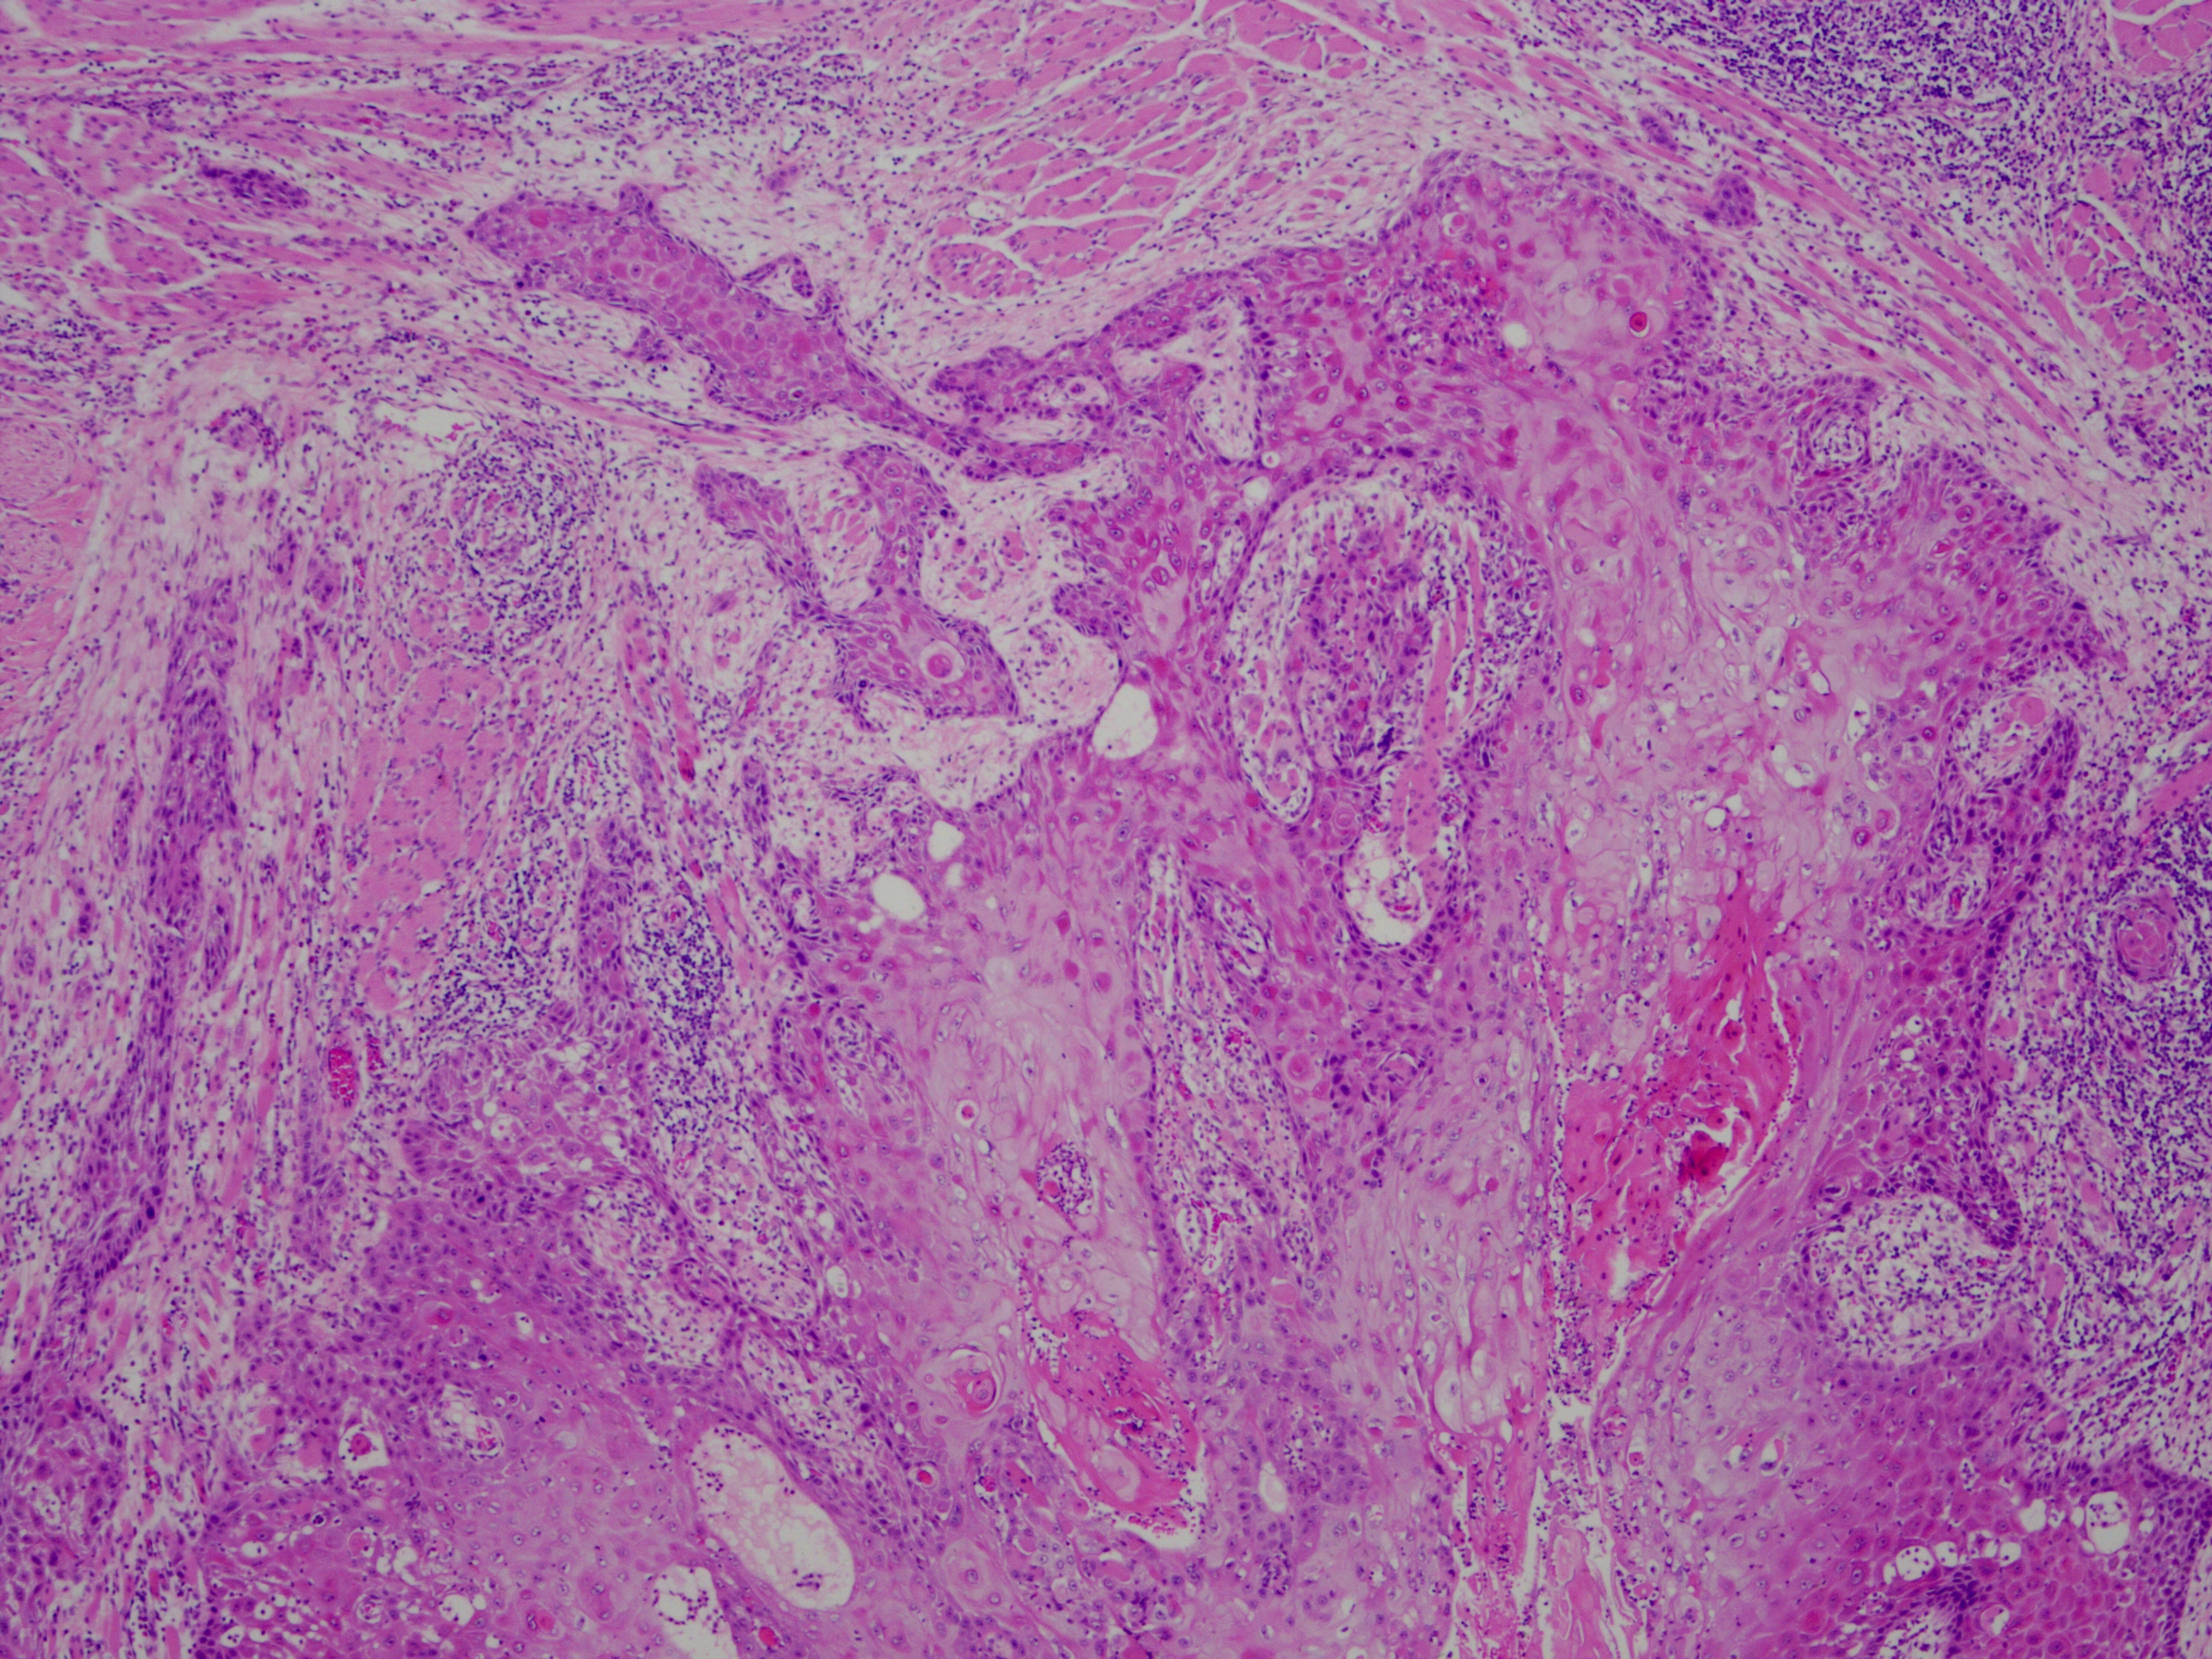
Figure 1. H&E, original magnification x40.
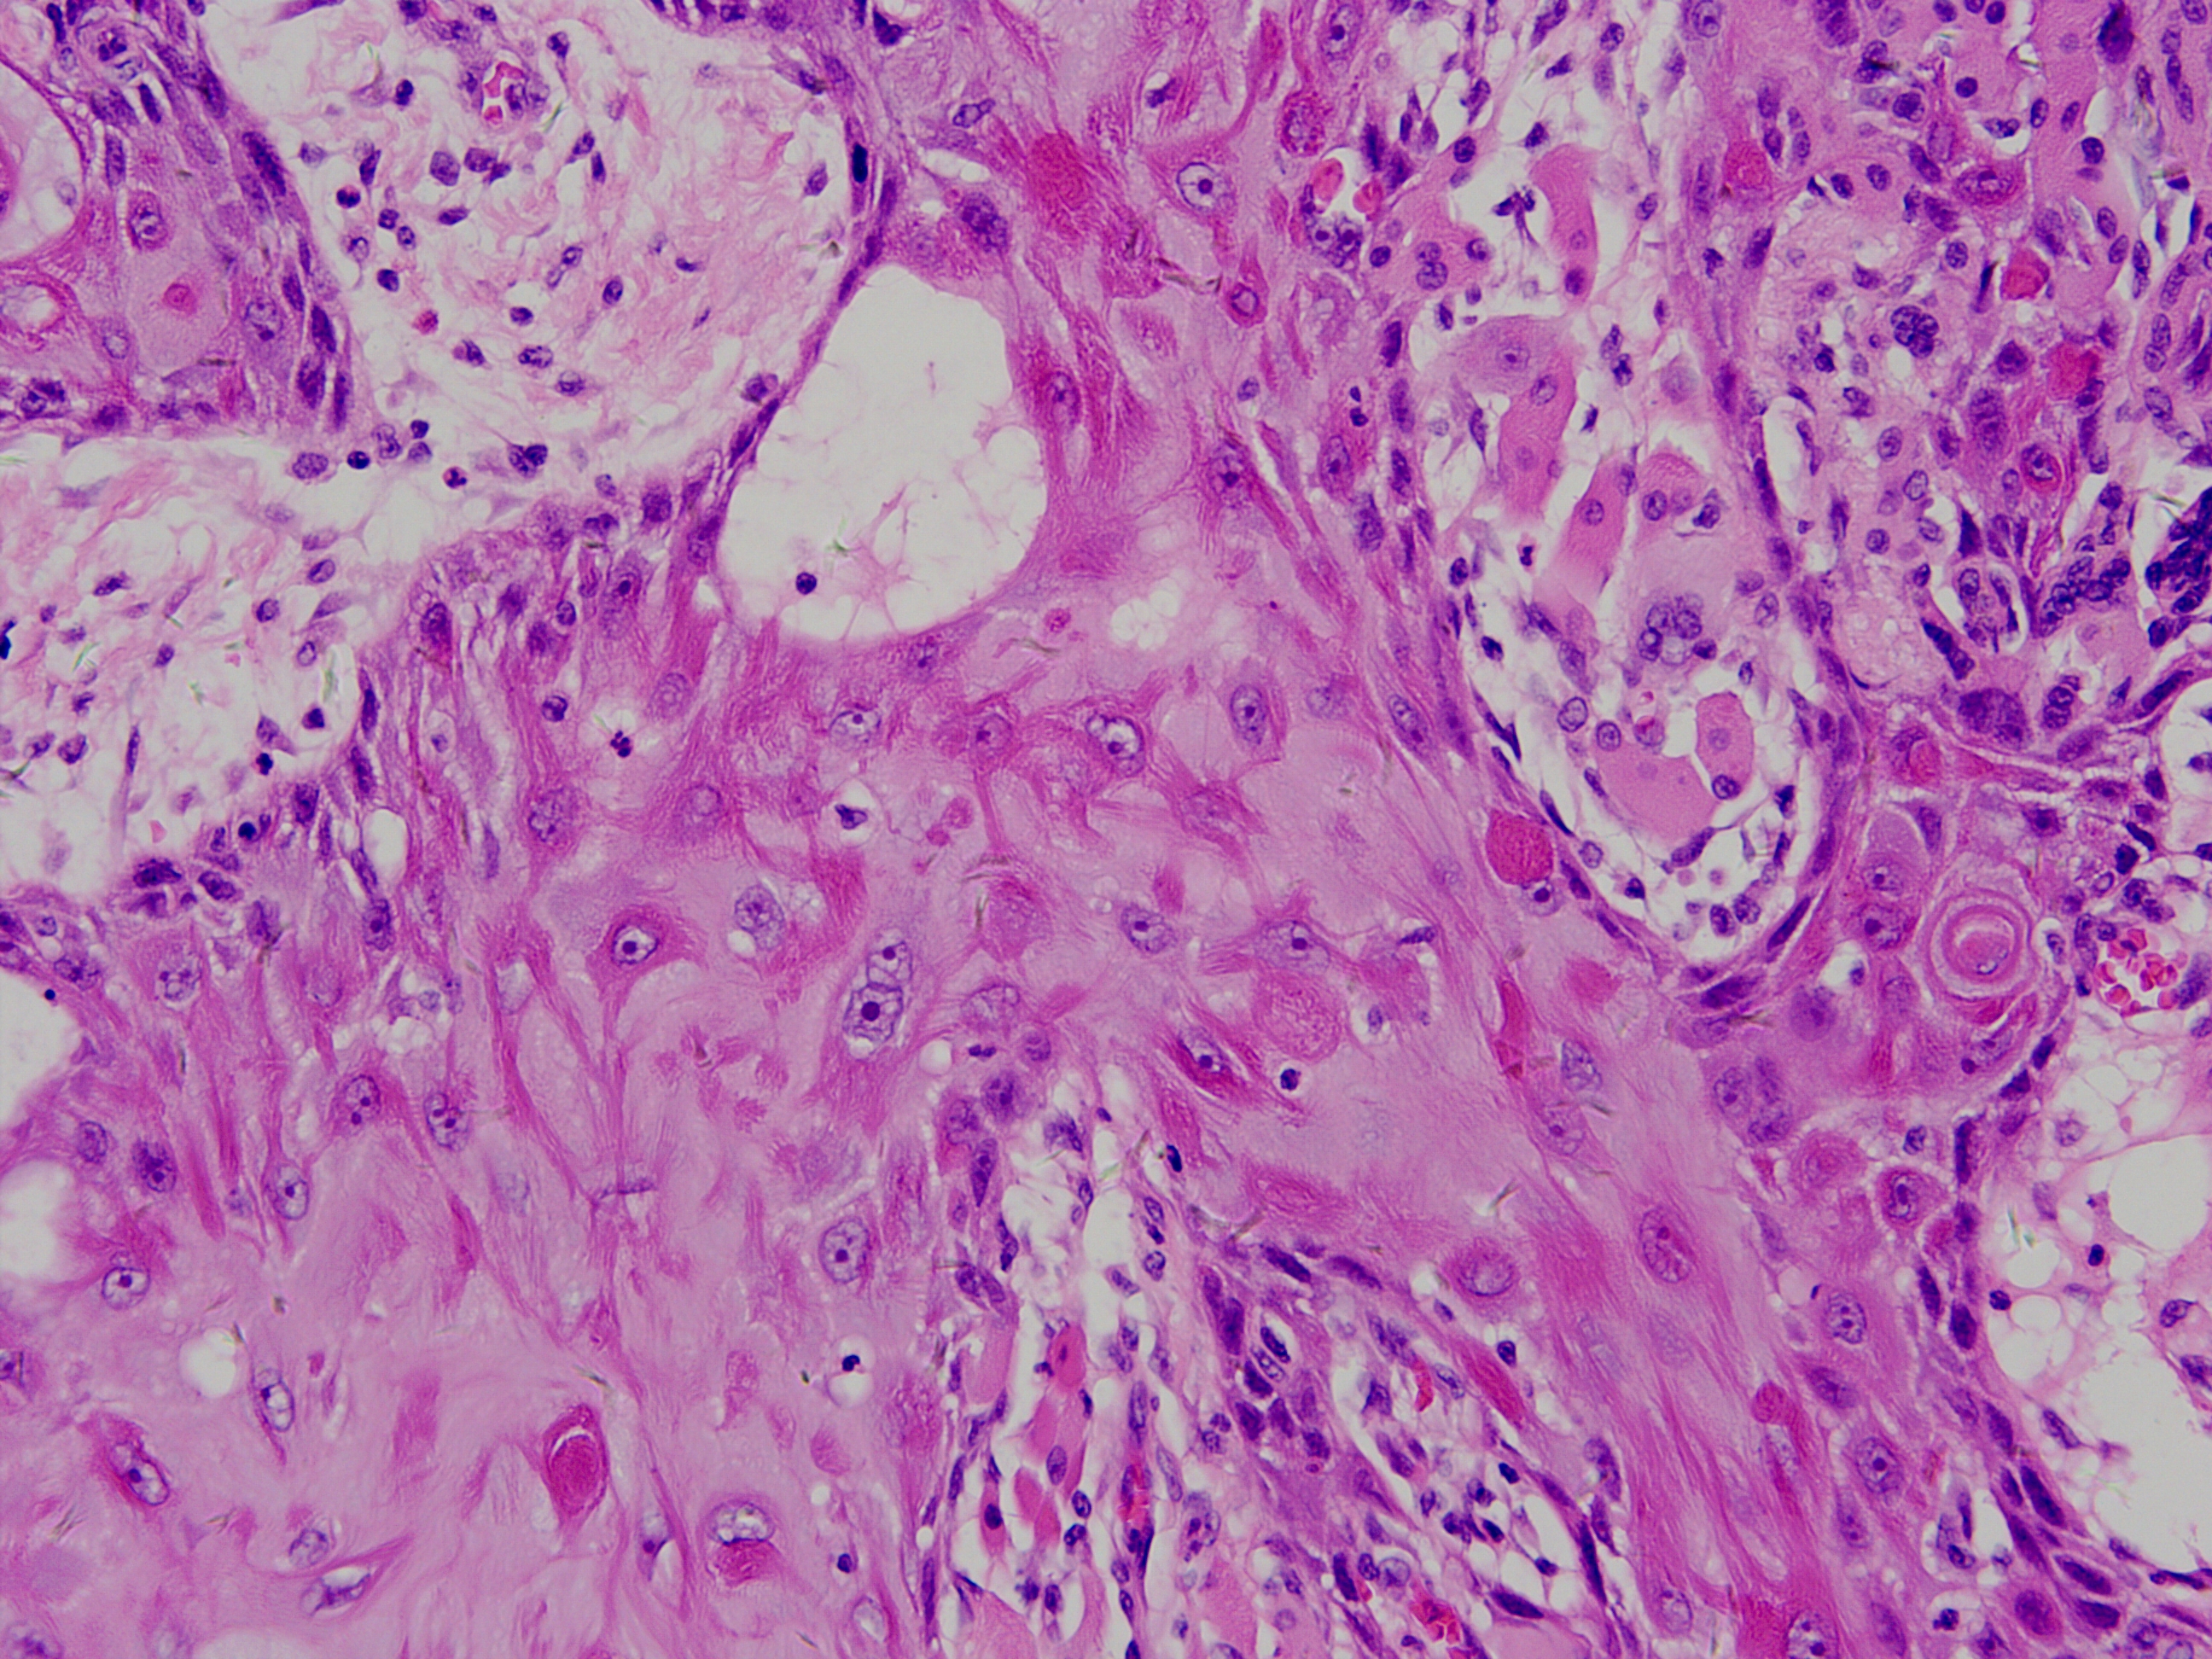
Figure 2. H&E, original magnification x200.
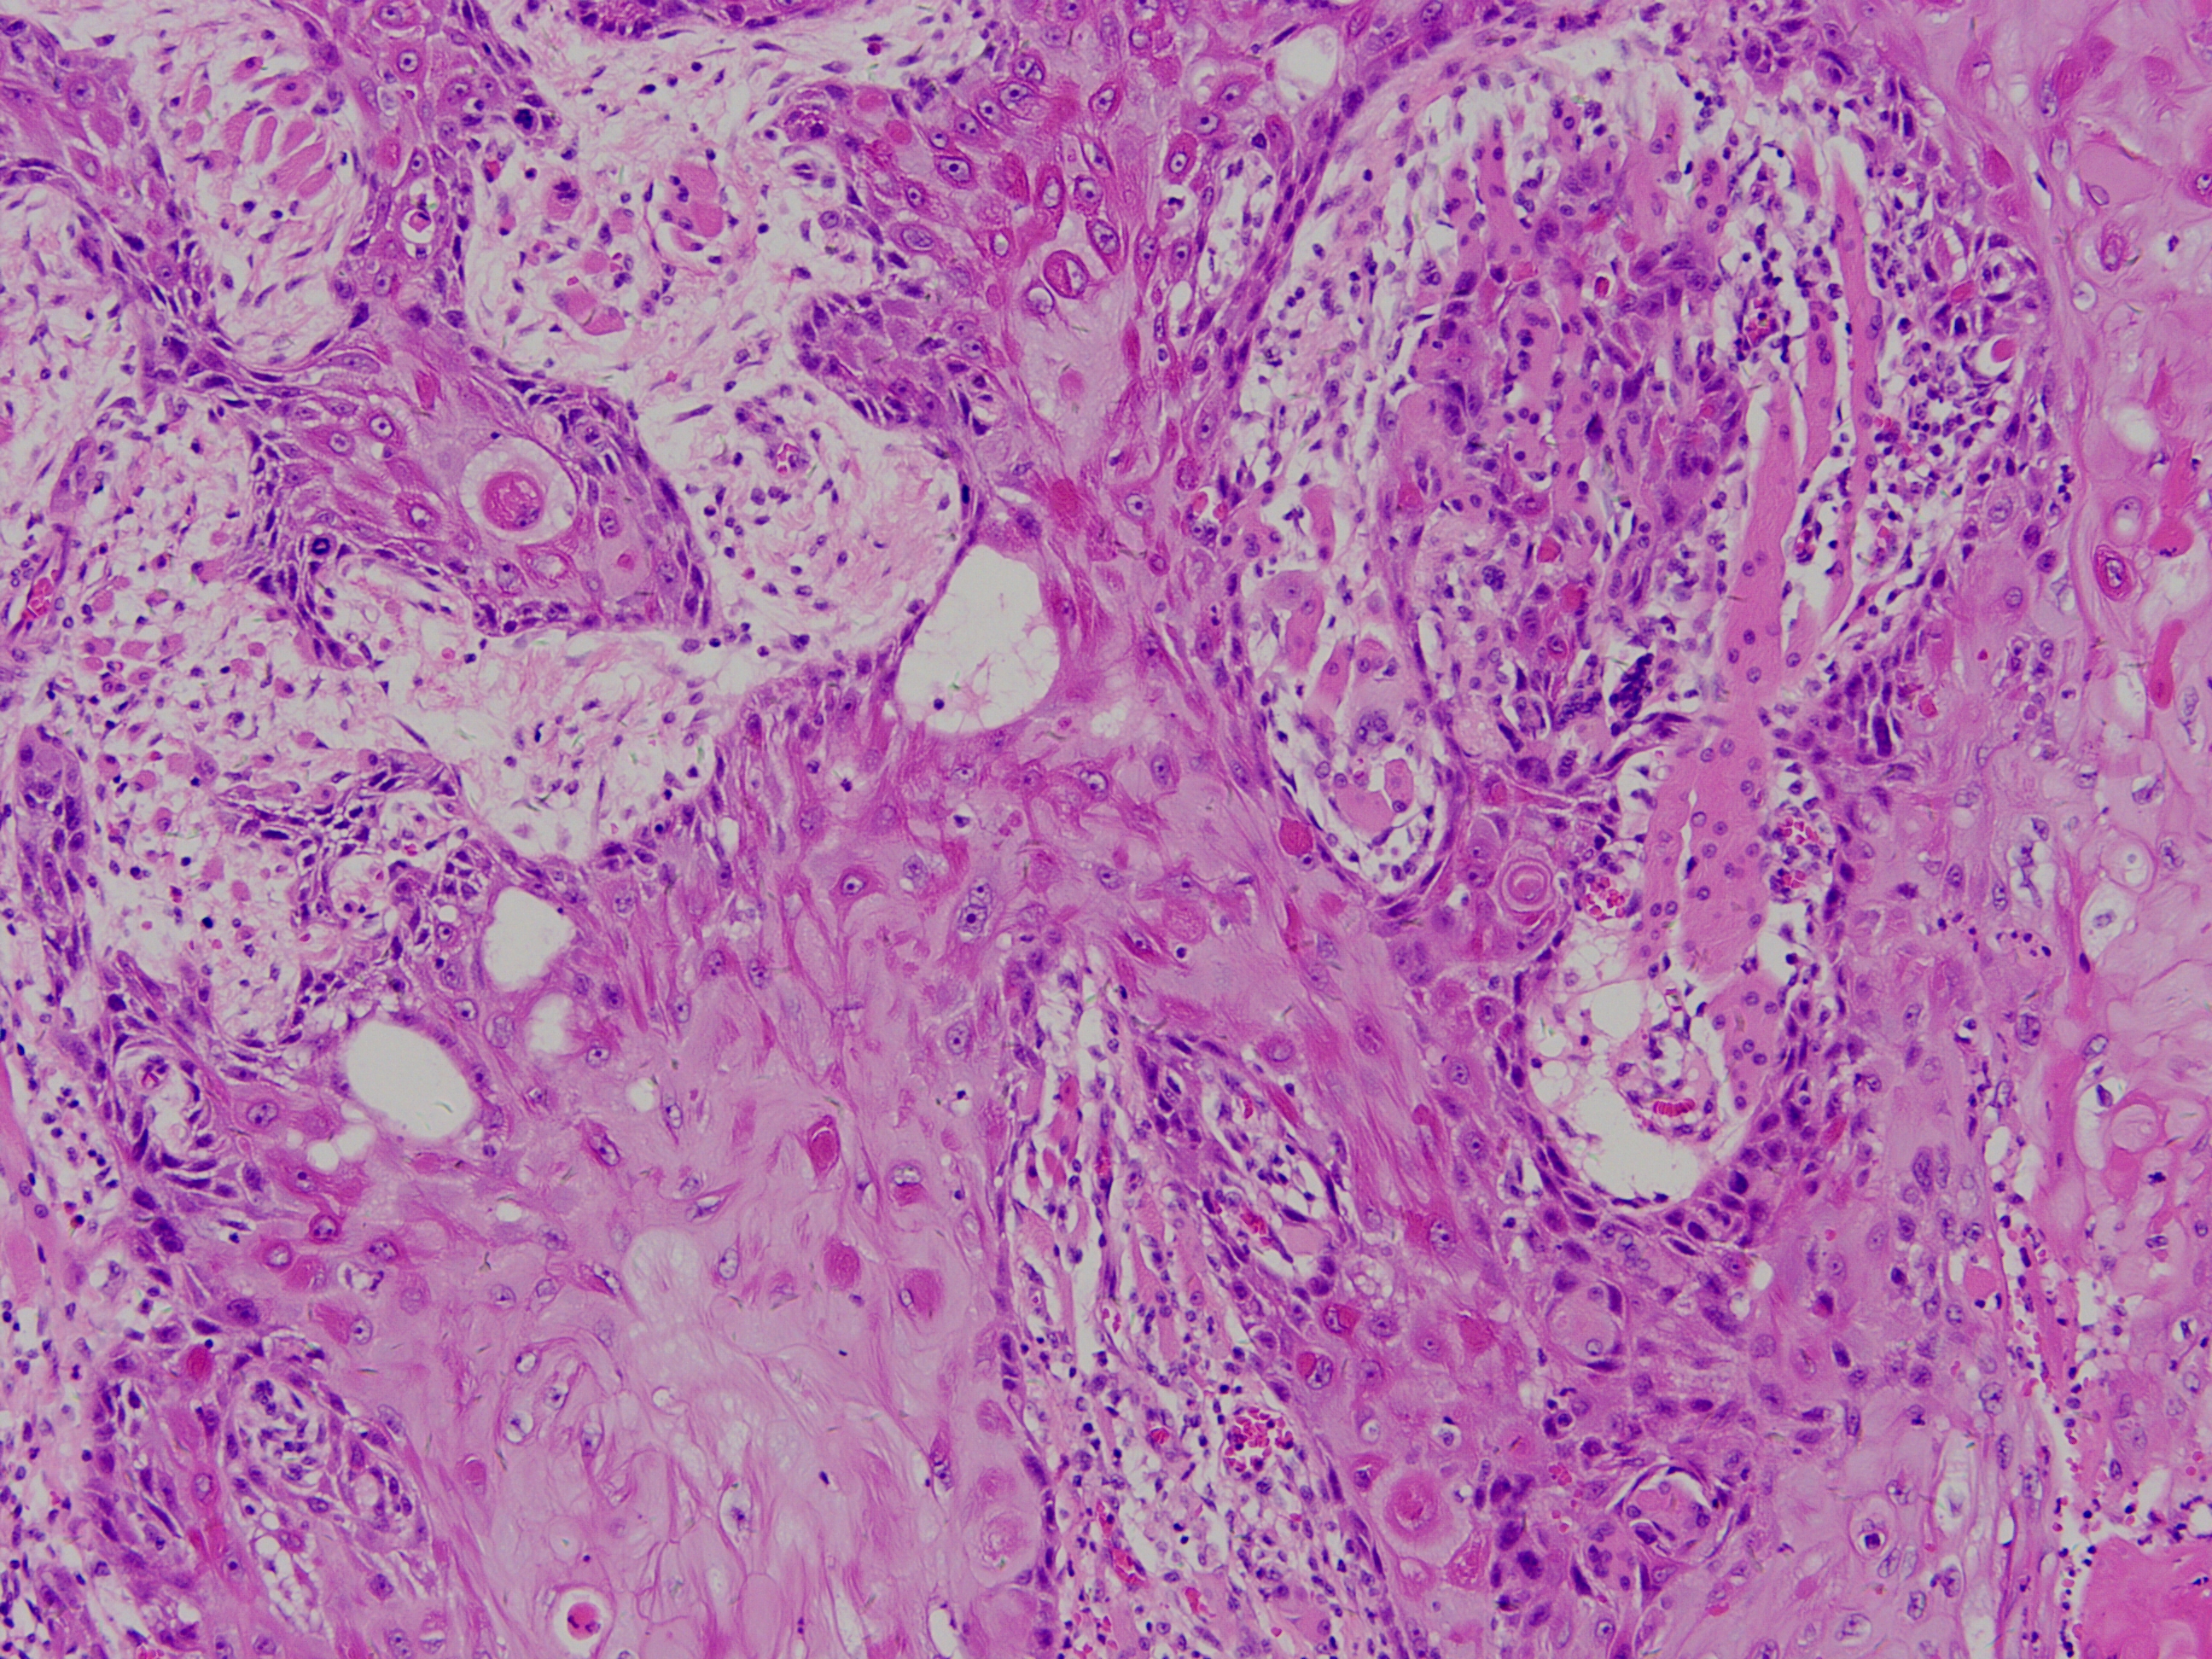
Figure 3. H&E, original magnification x100.
Paraffin section from the tongue, H&E: three views of one area from the tumor core.
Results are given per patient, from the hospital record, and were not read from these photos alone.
The diagnosis is well differentiated squamous cell carcinoma (G1). The record shows no vascular invasion, perineural invasion or lymph node metastasis. The record gives the resection margin as negative.